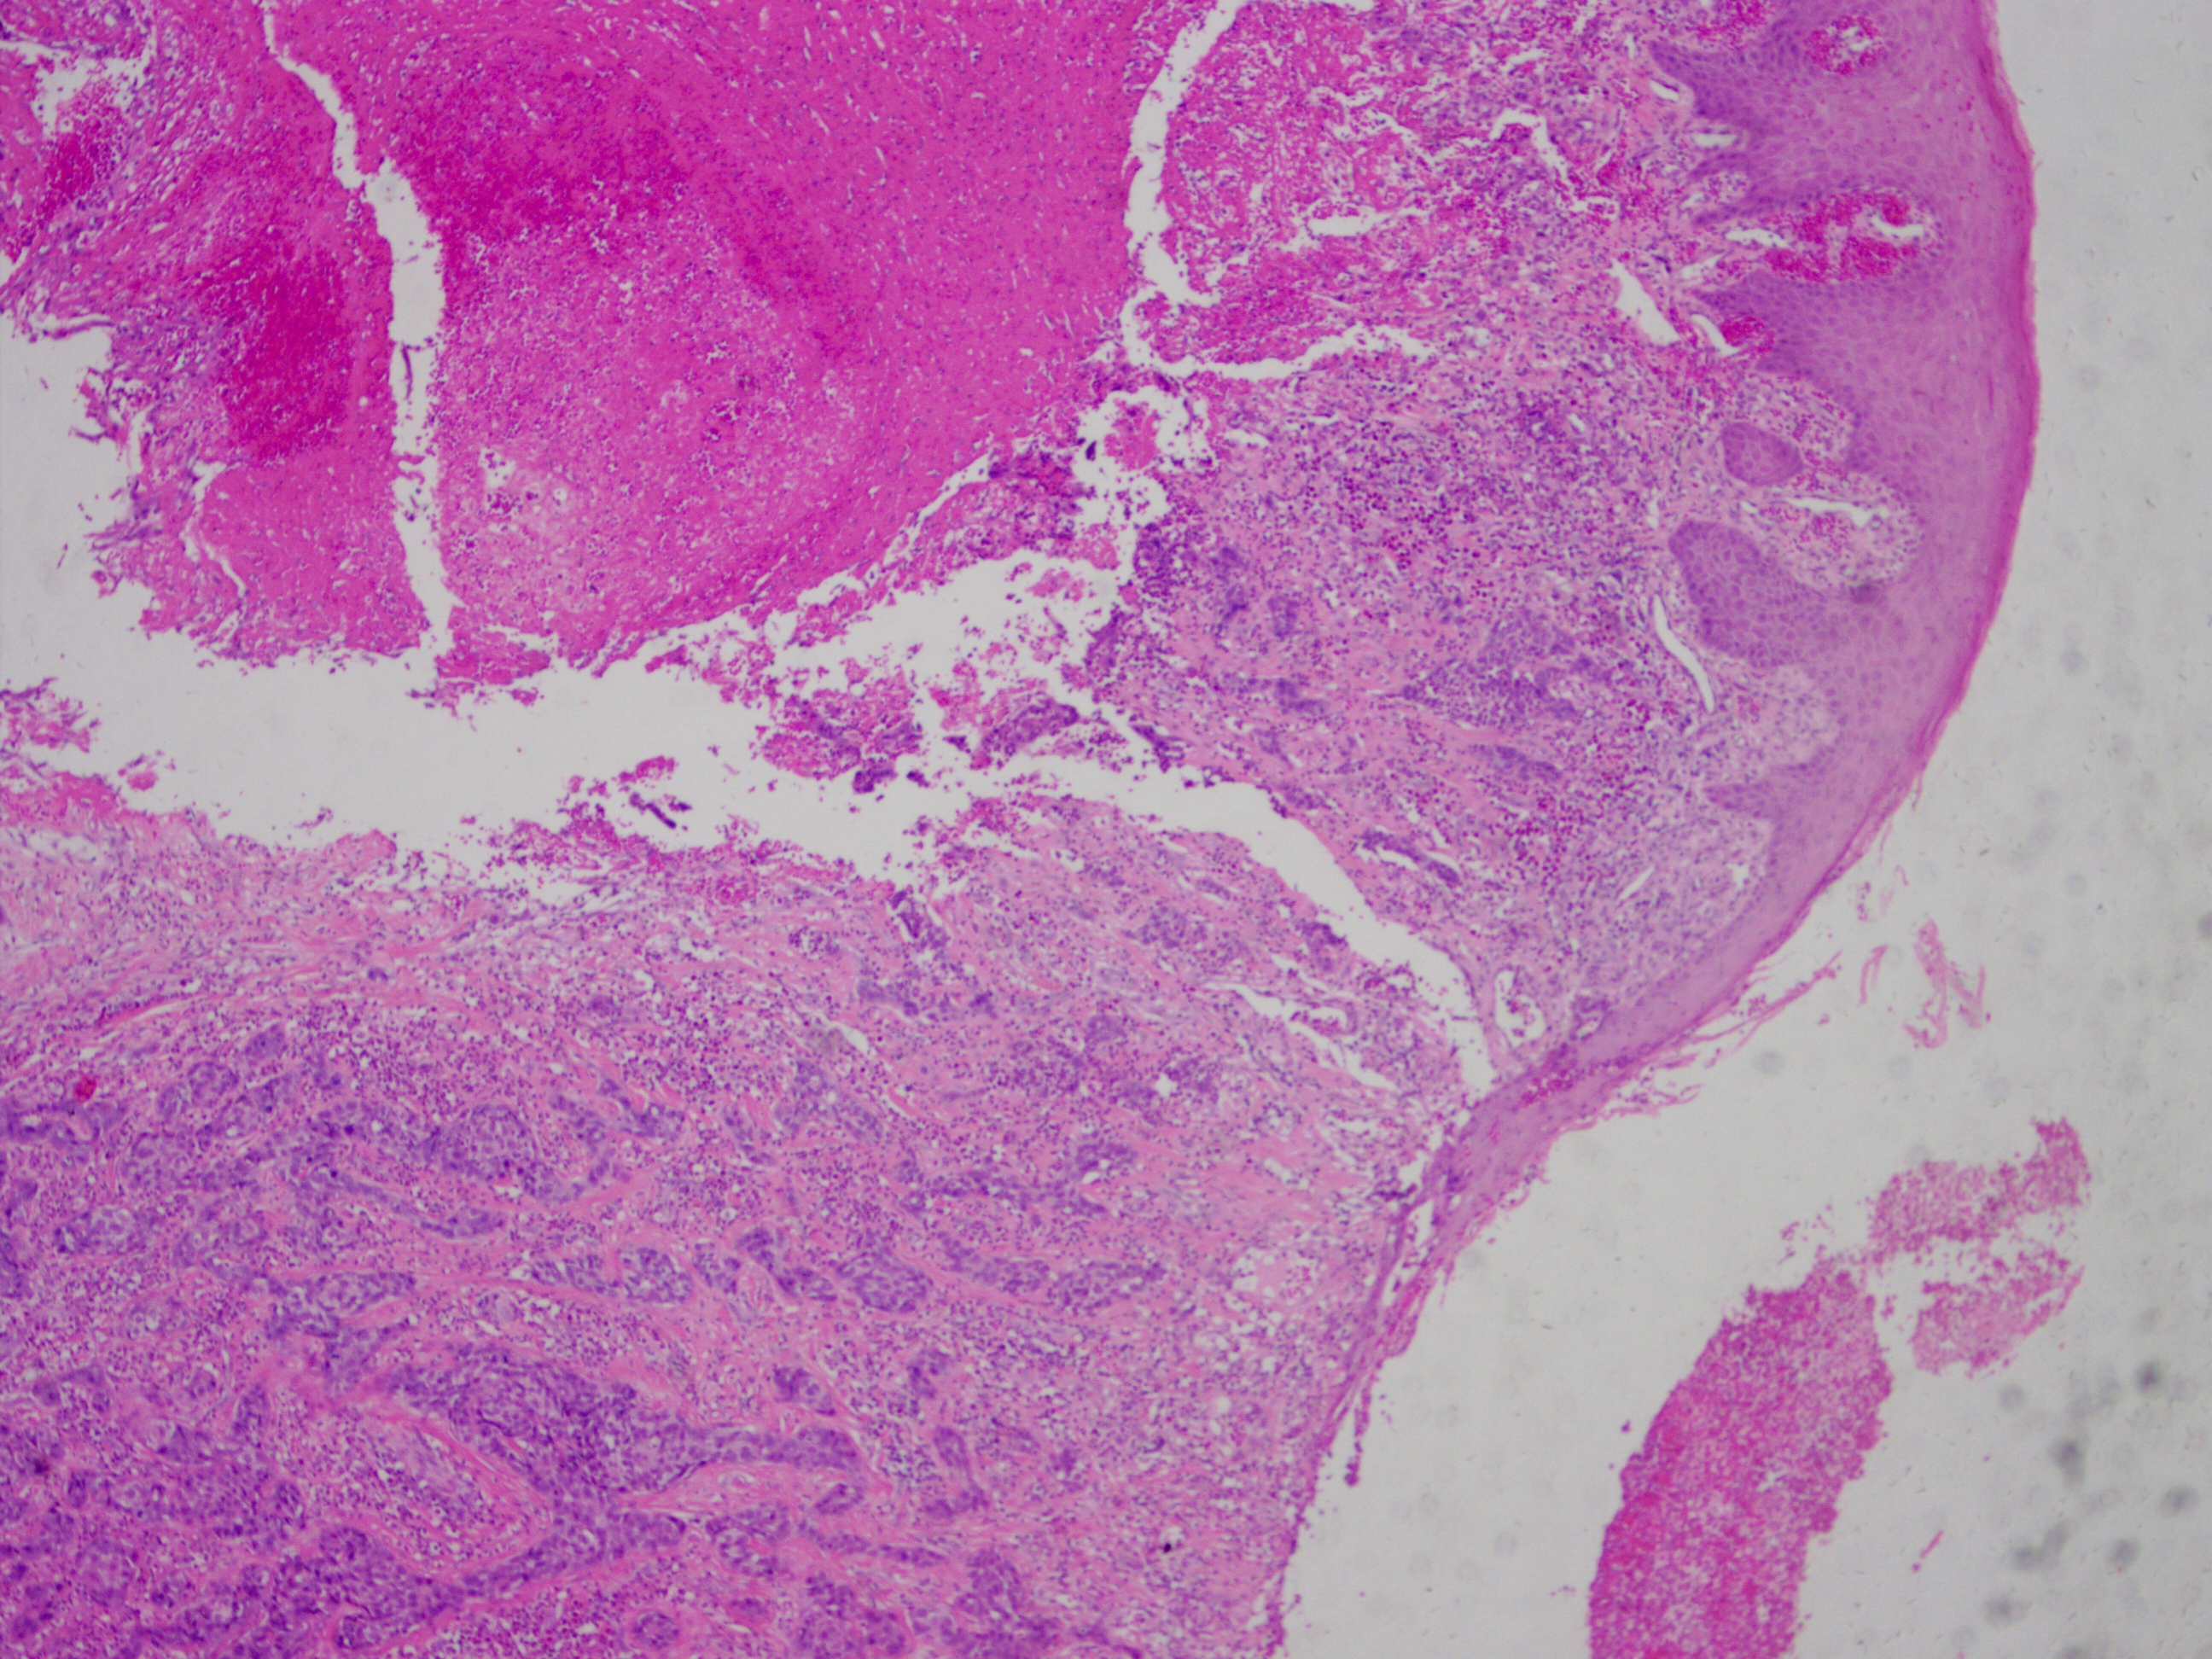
Figure 1. H&E, original magnification x40.
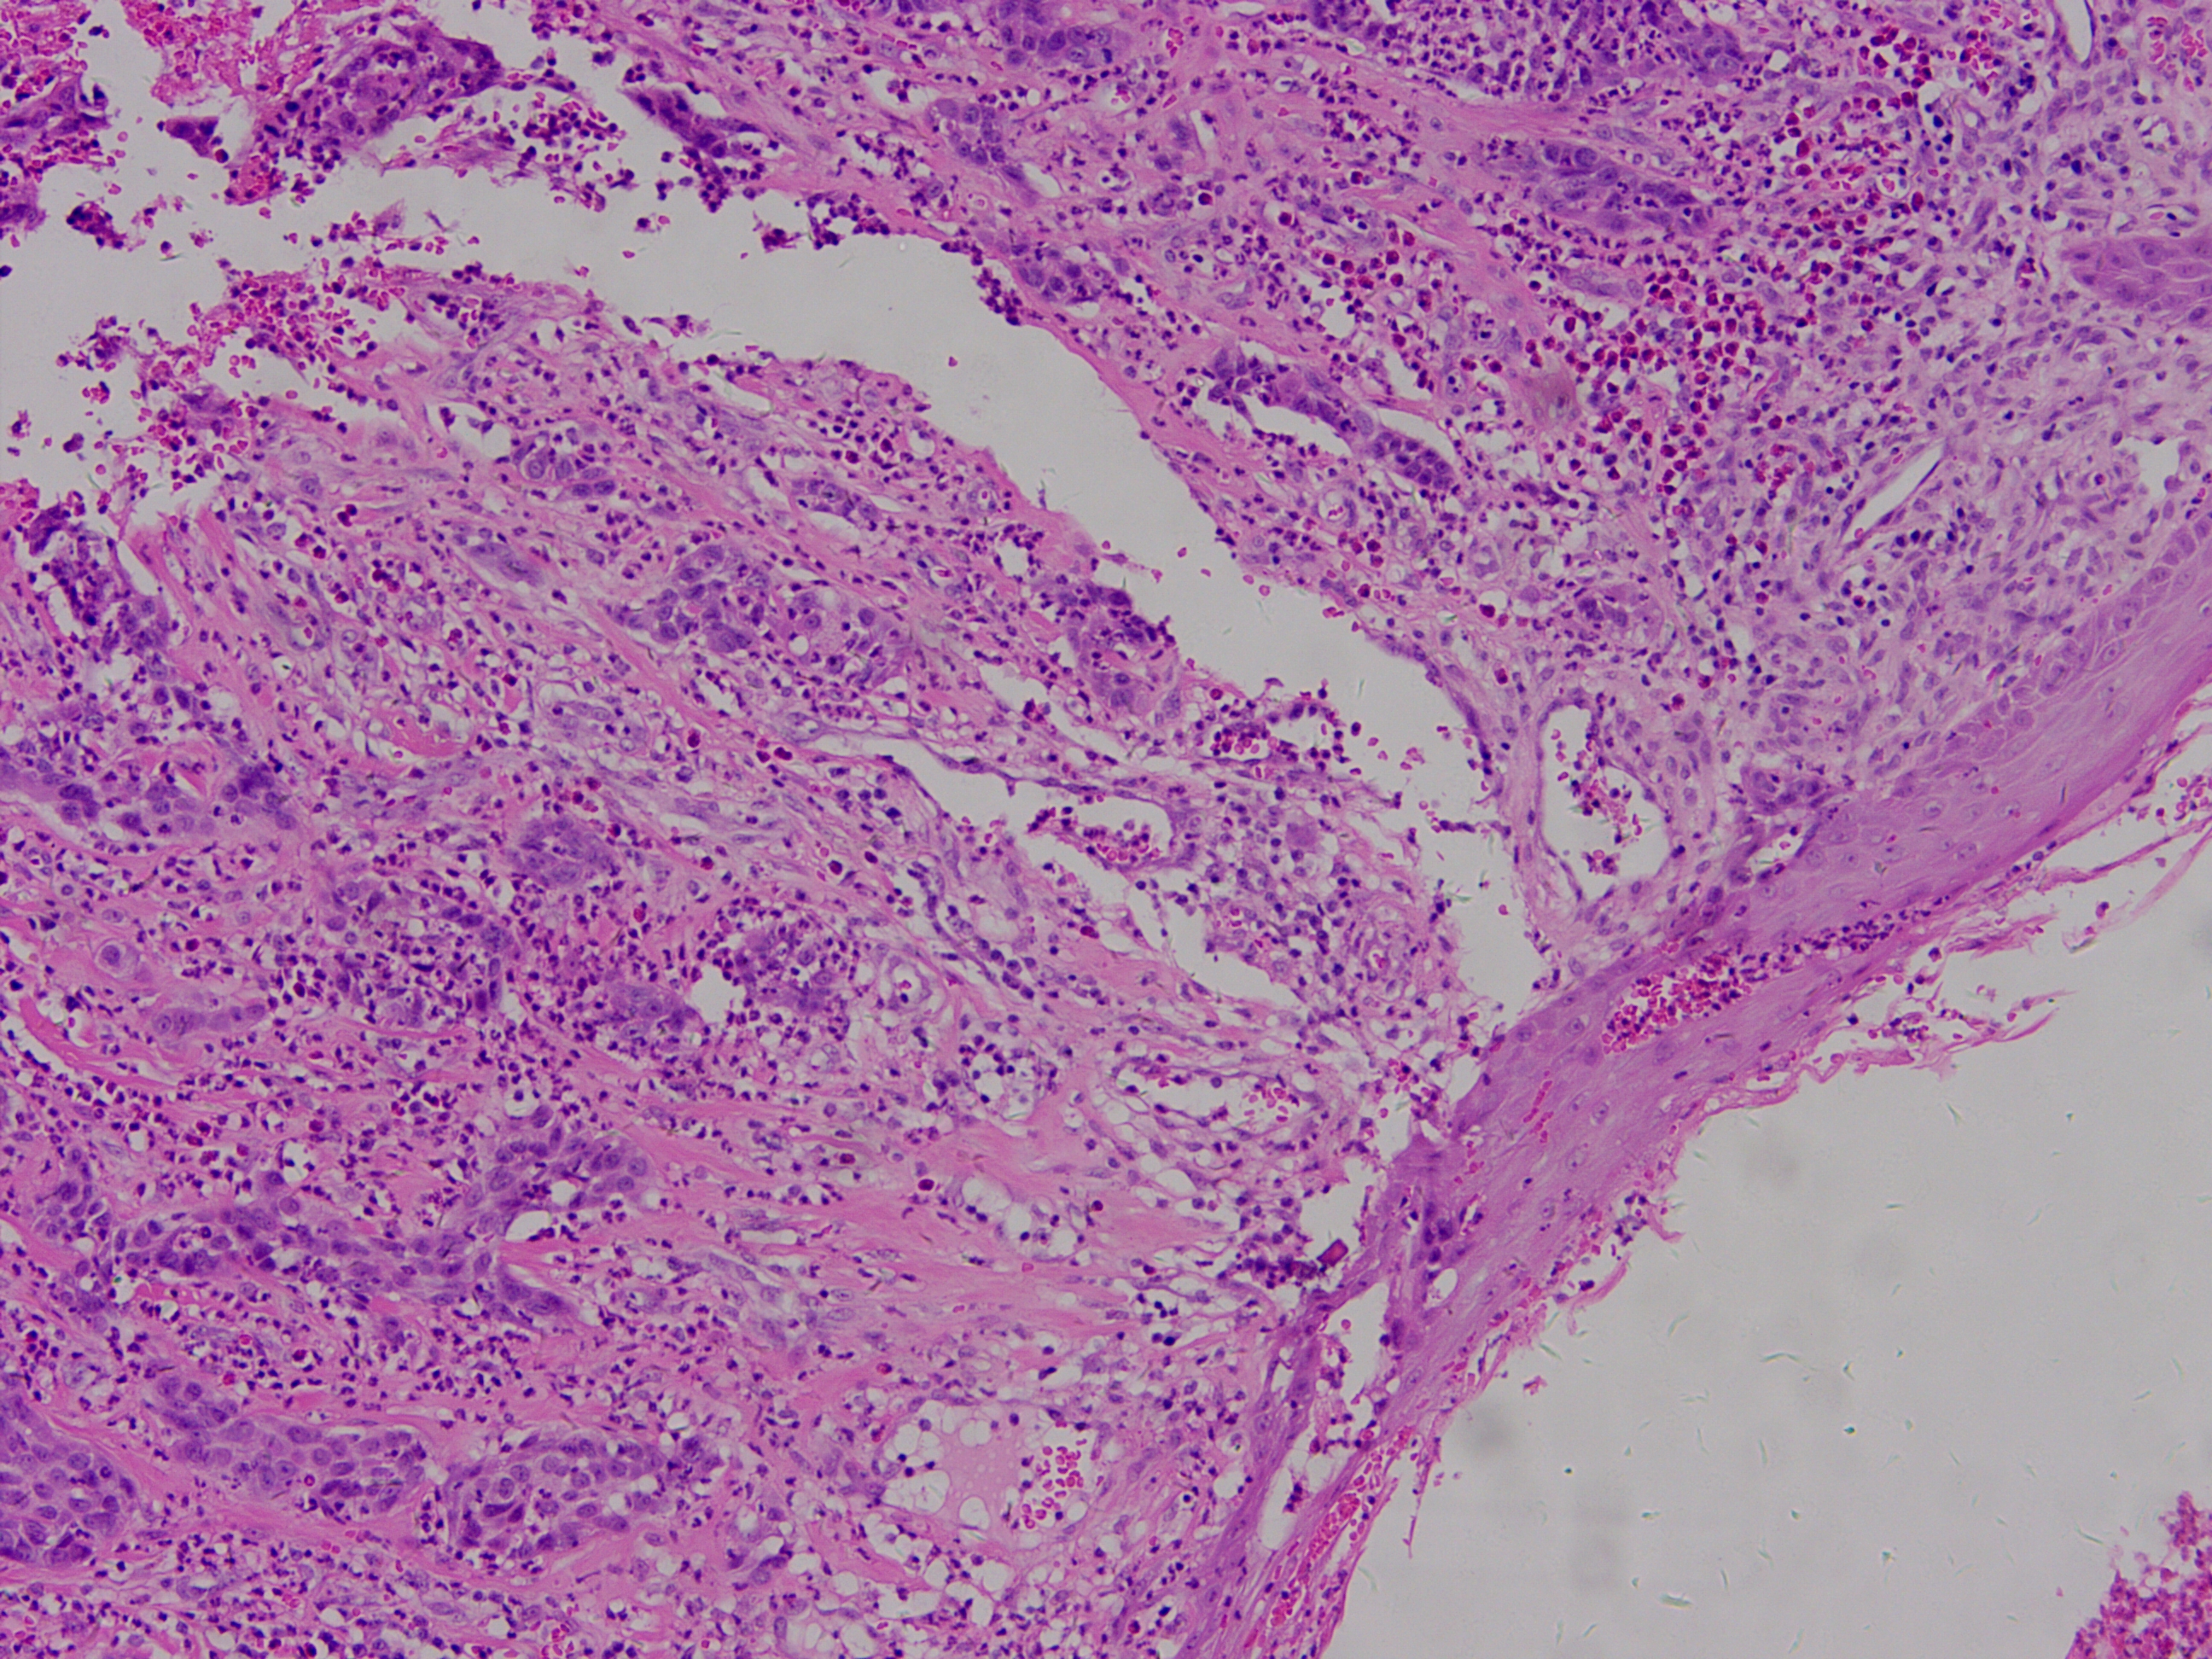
Figure 2. H&E, original magnification x100.
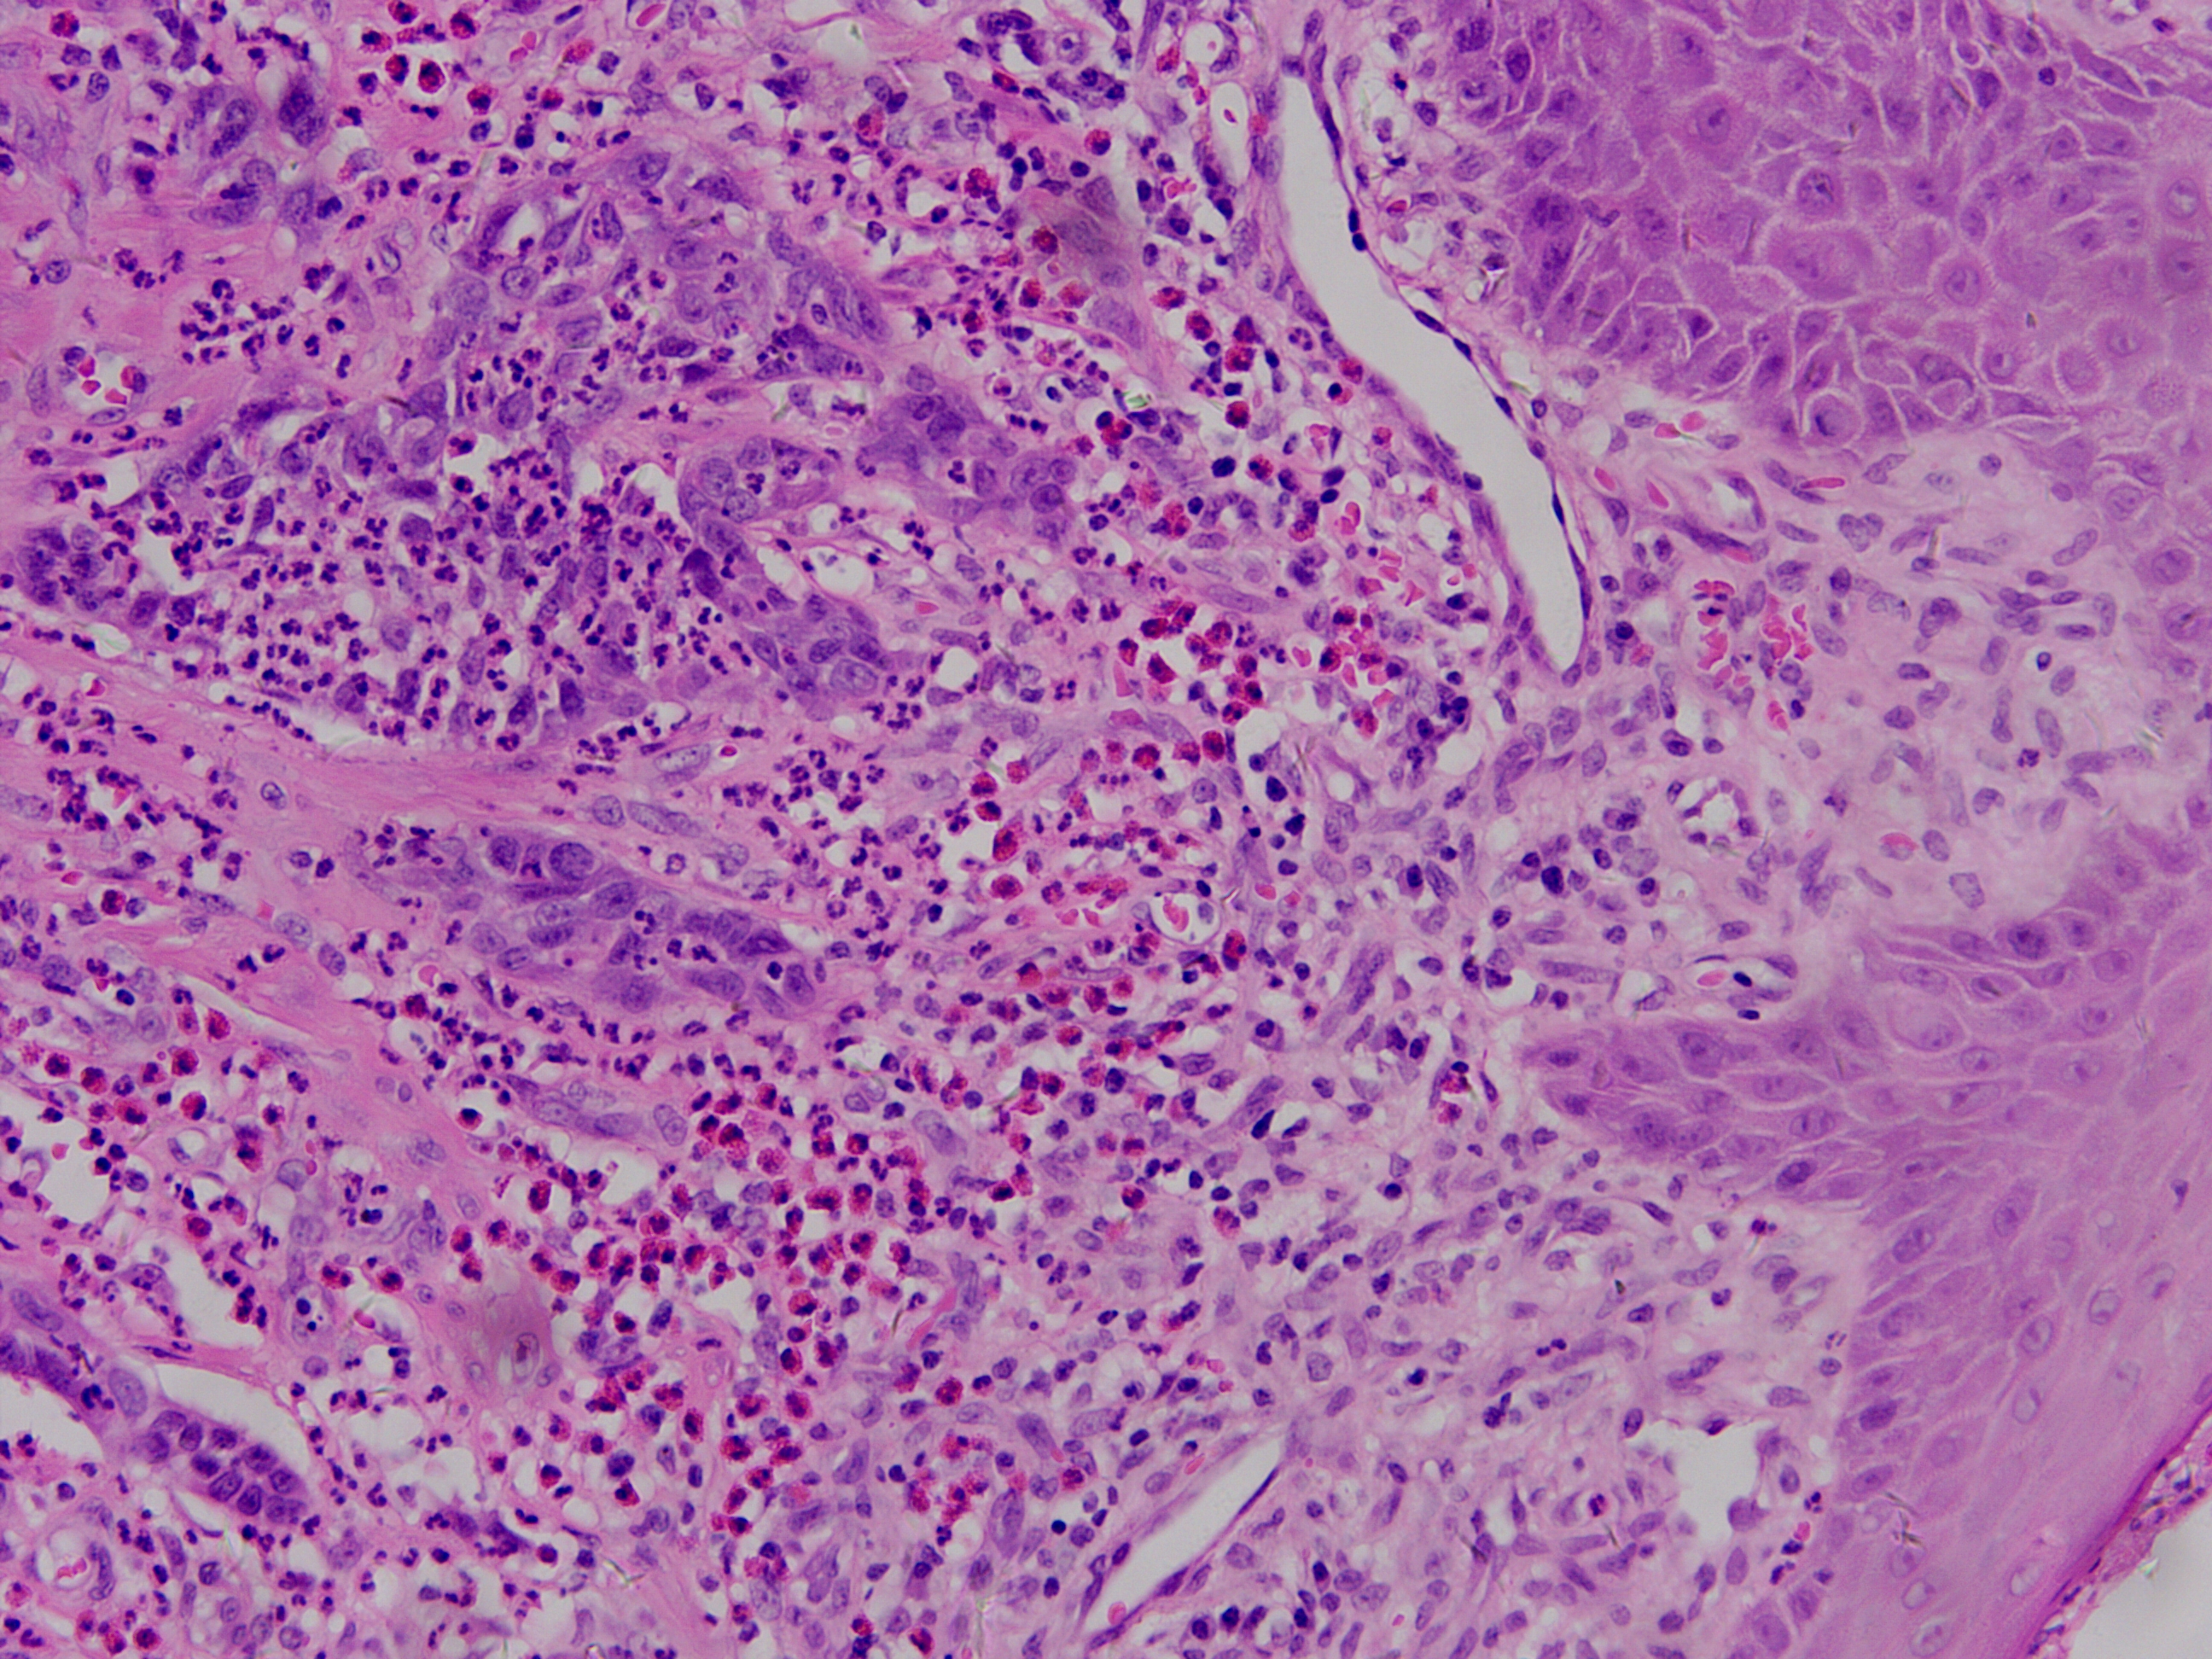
Figure 3. H&E, original magnification x200.
Light microscopy, hematoxylin and eosin stain, tissue from the oropharynx or palate. In view is the lesion.
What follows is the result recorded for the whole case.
Diagnosis: squamous cell carcinoma
Differentiation: poorly differentiated